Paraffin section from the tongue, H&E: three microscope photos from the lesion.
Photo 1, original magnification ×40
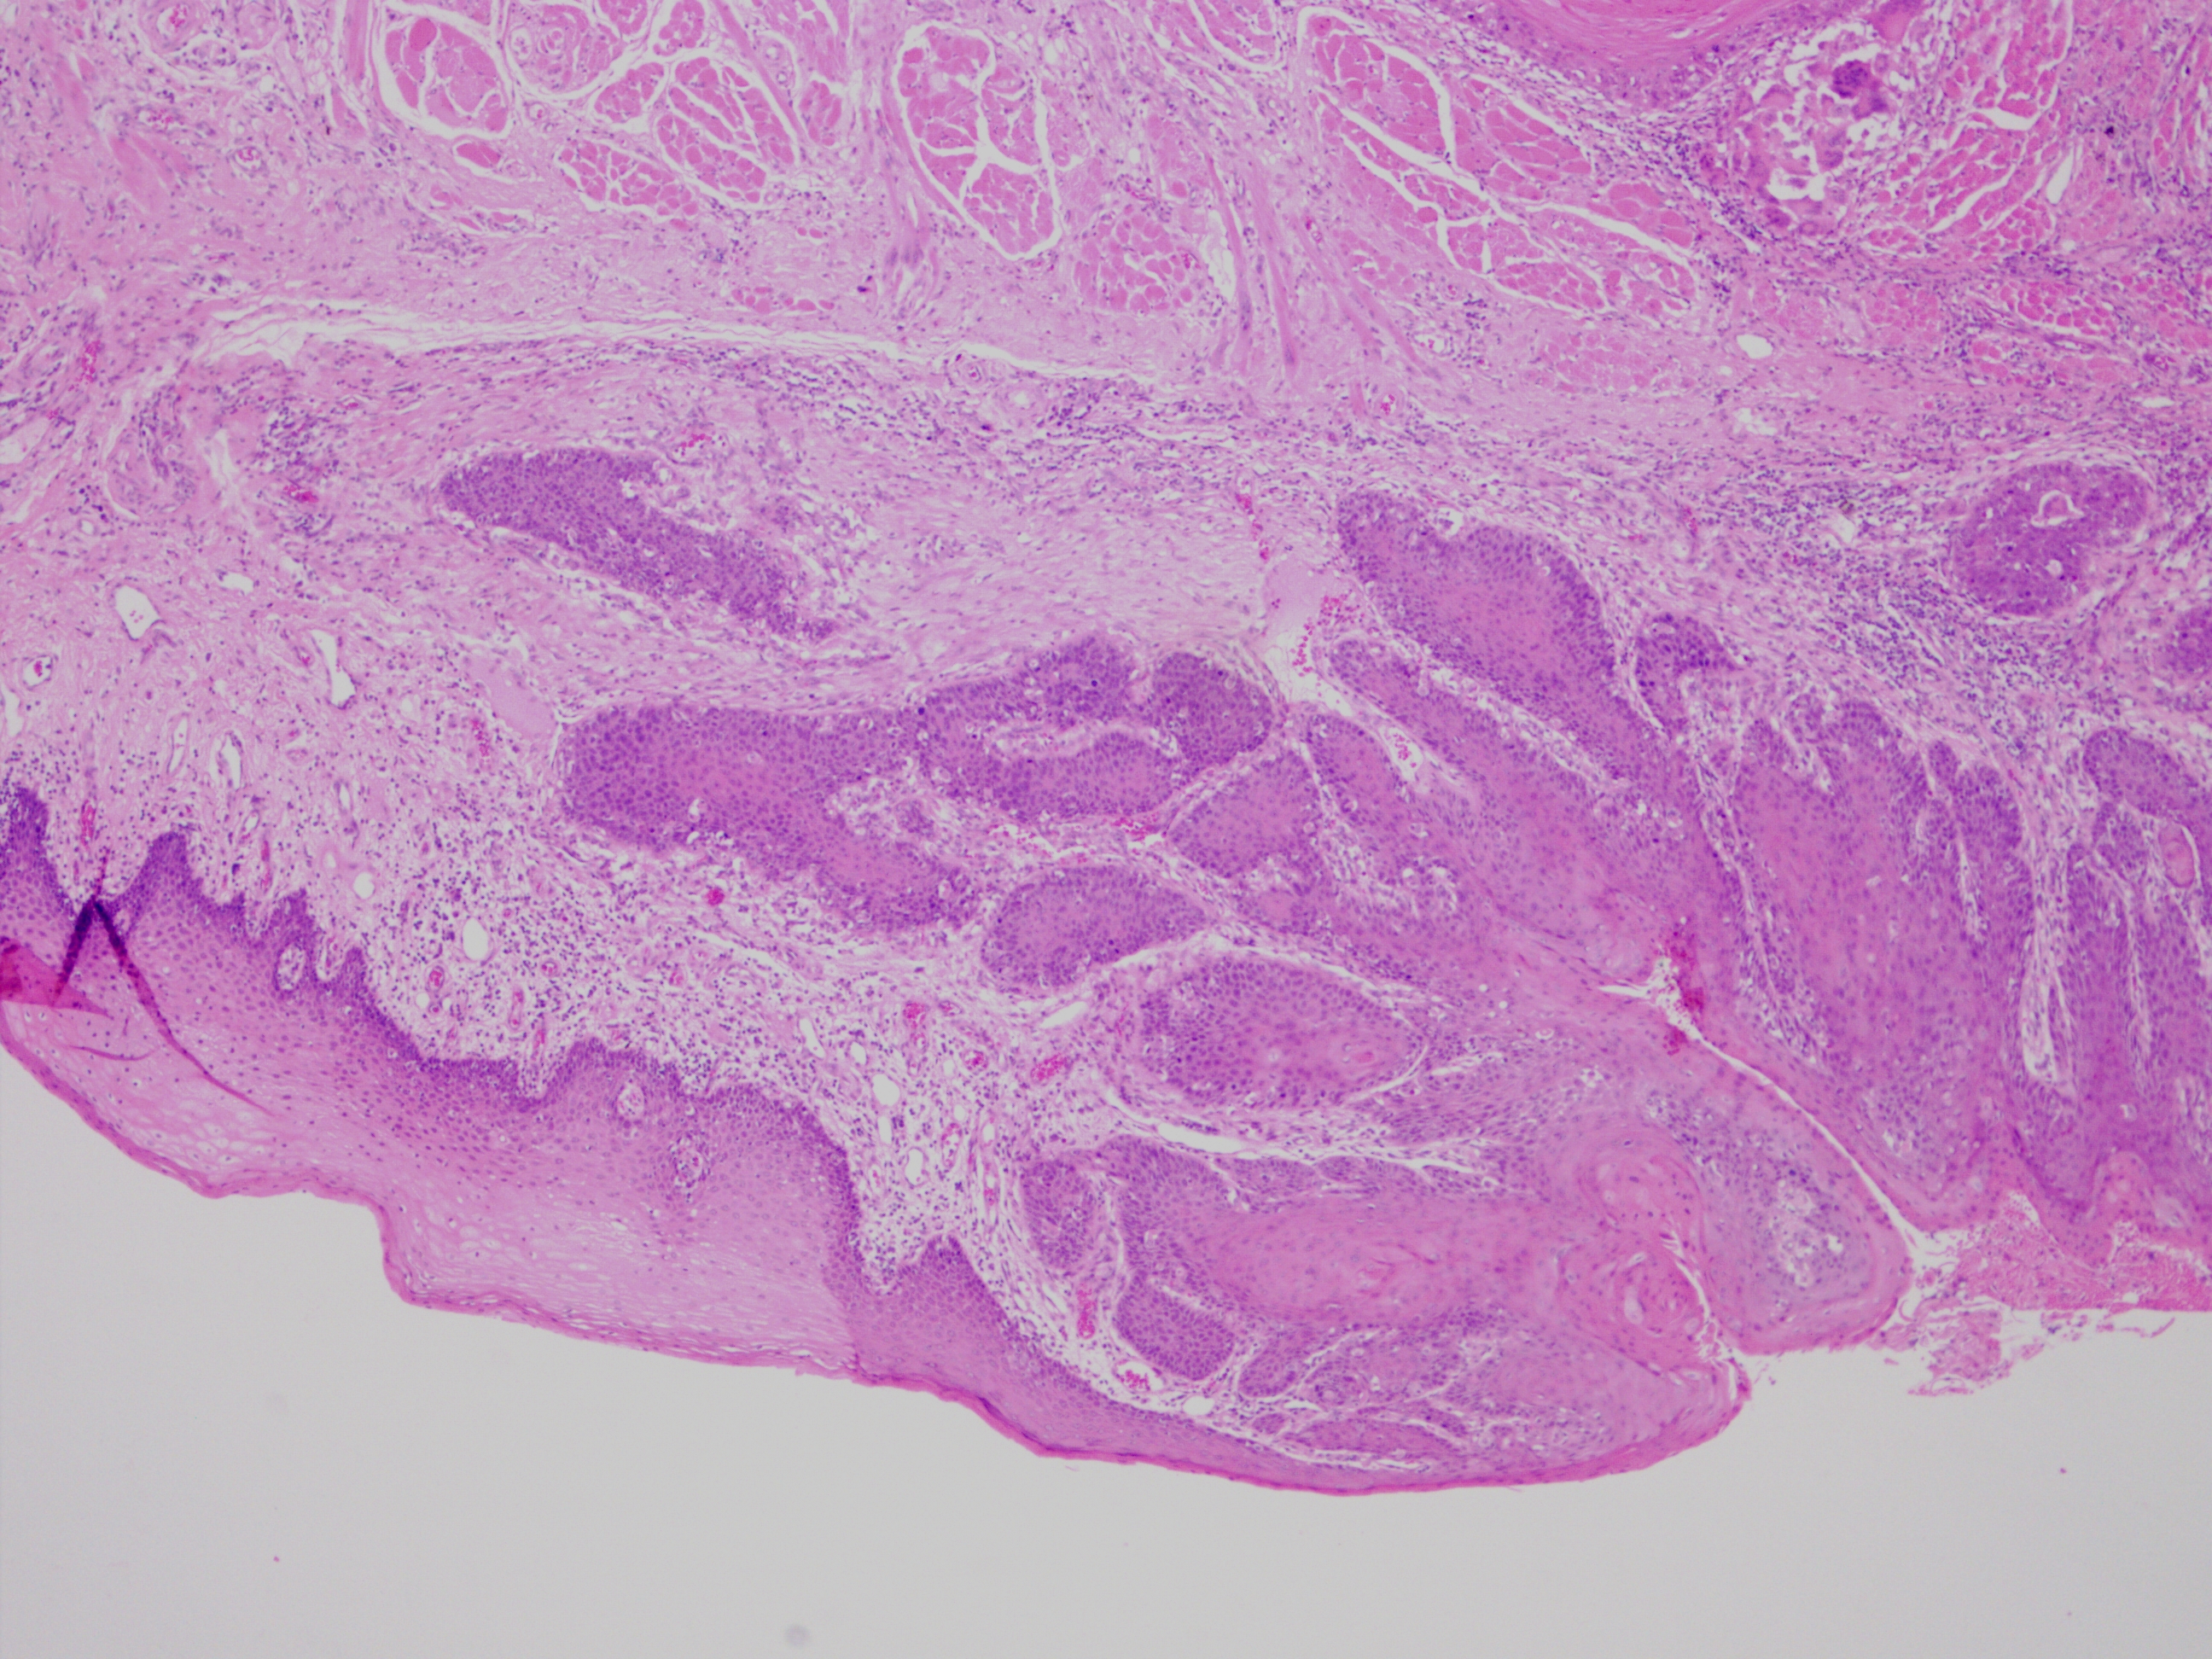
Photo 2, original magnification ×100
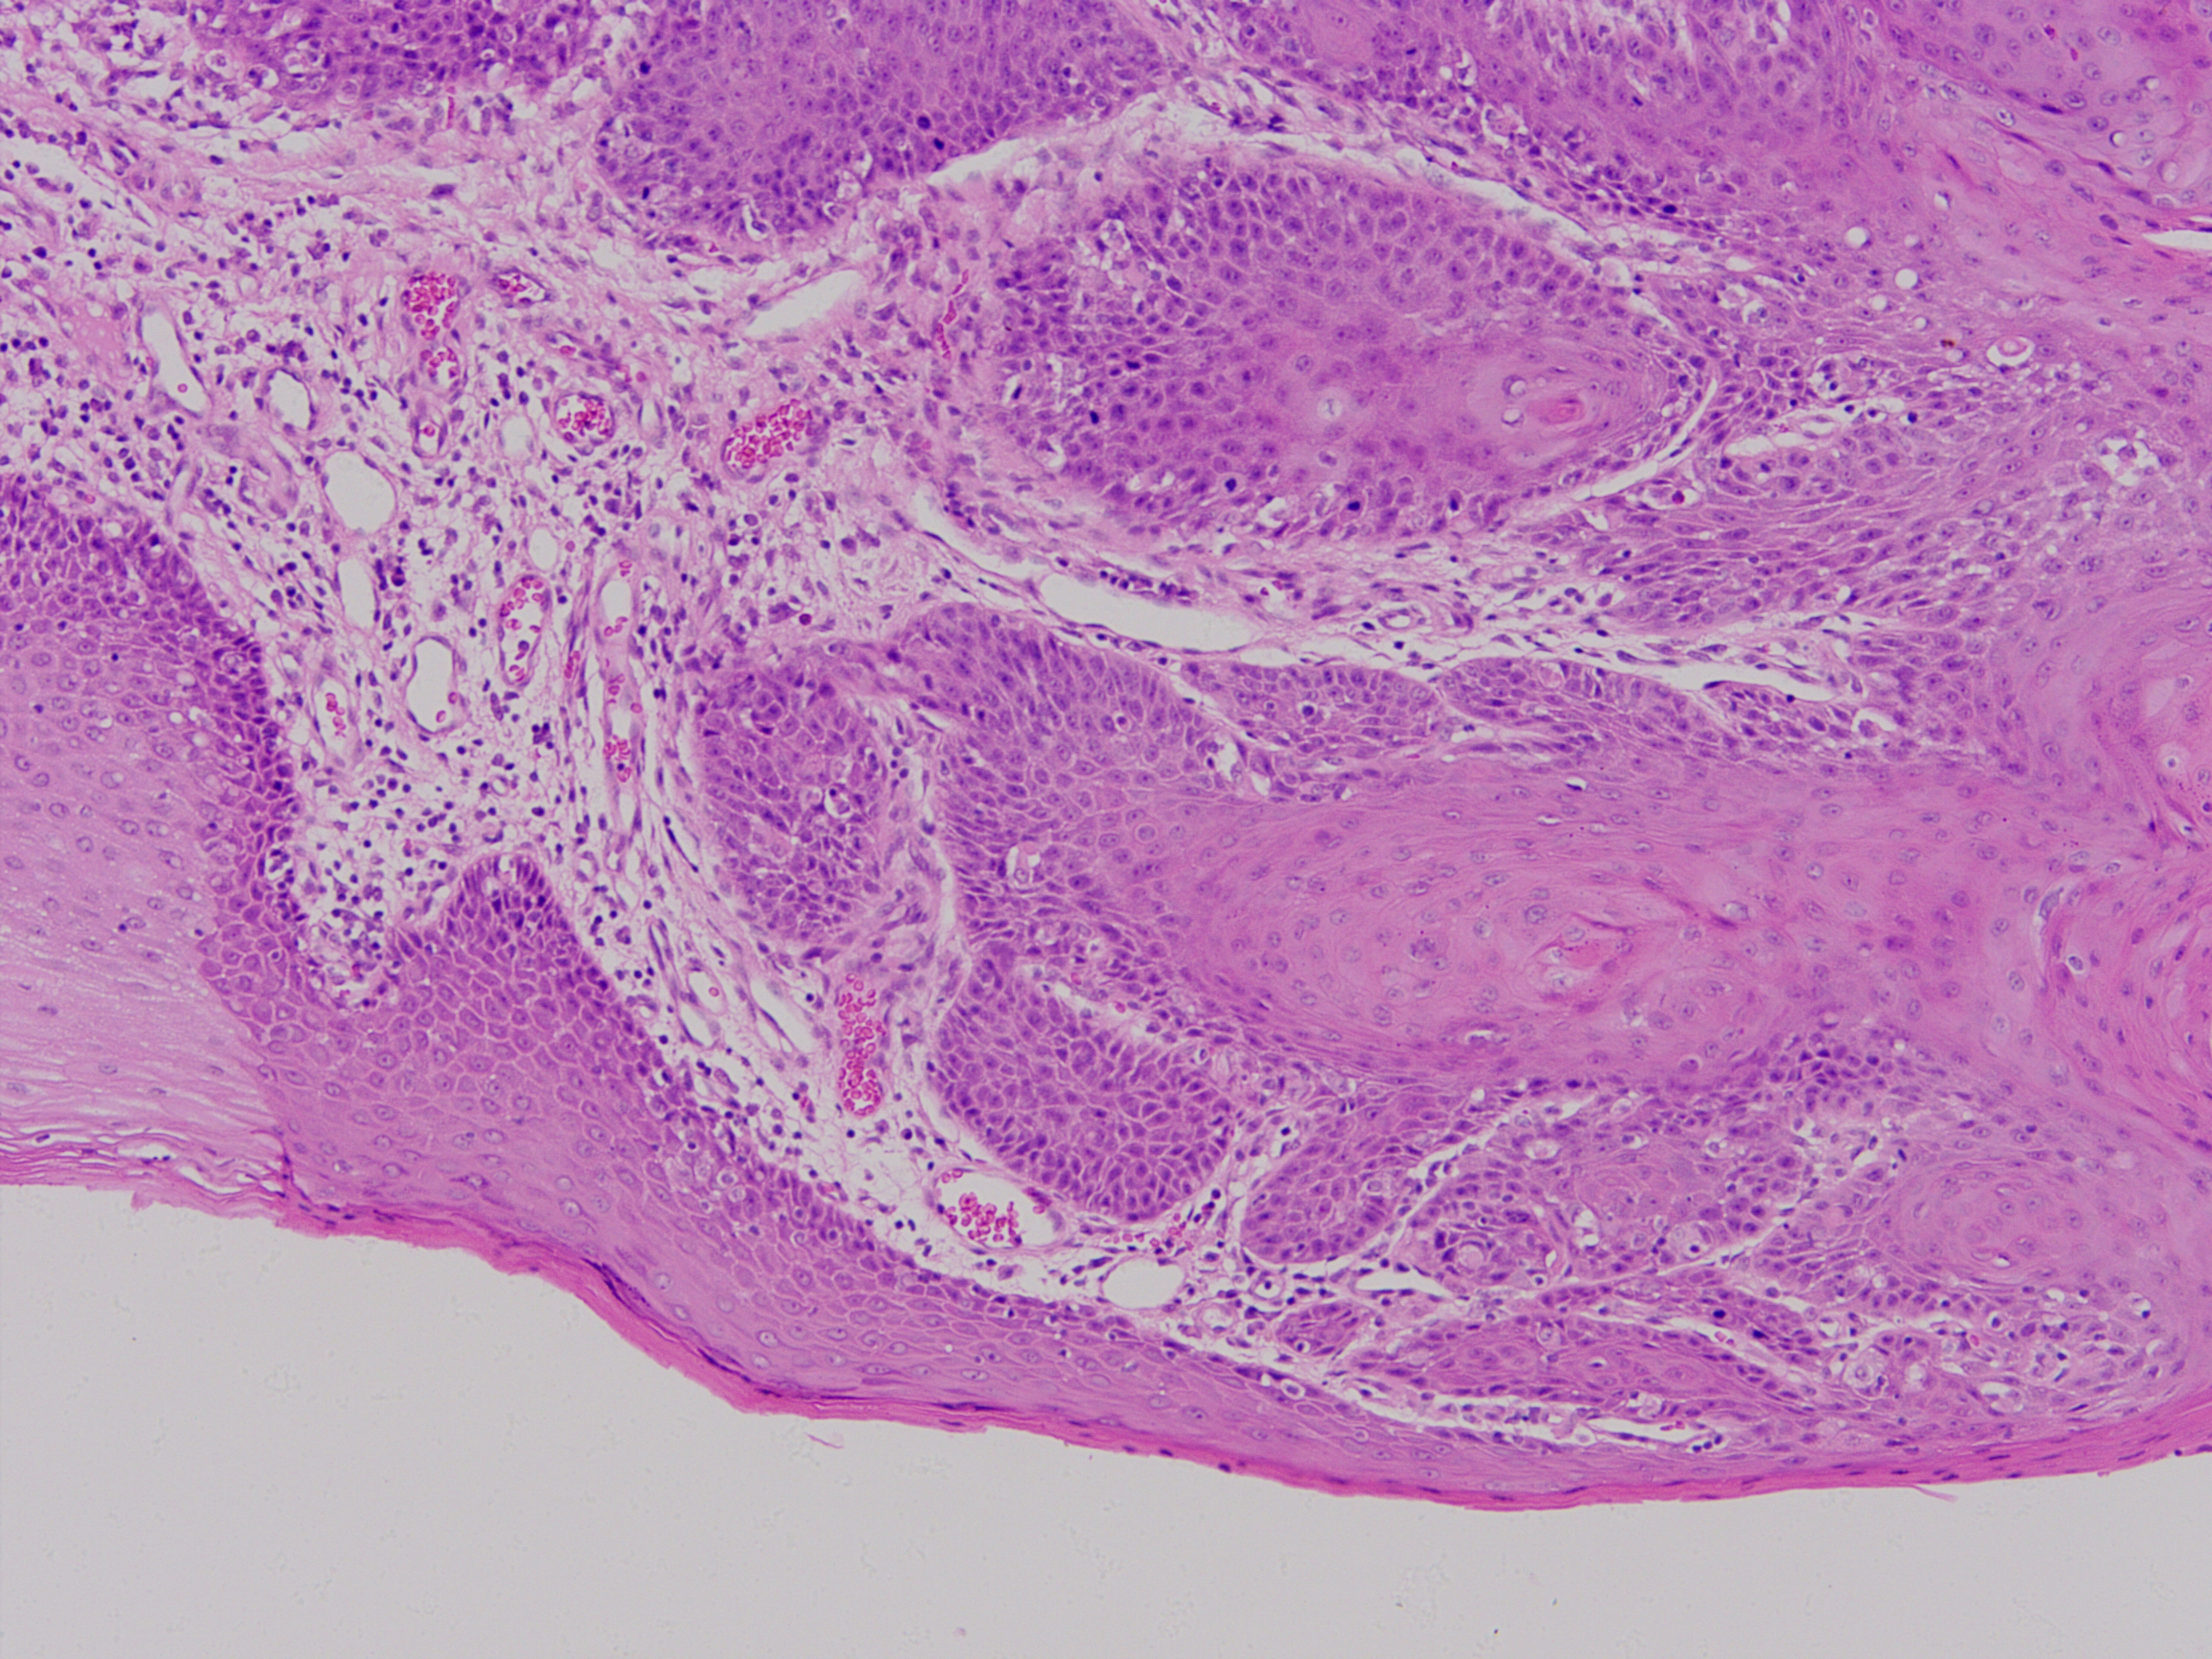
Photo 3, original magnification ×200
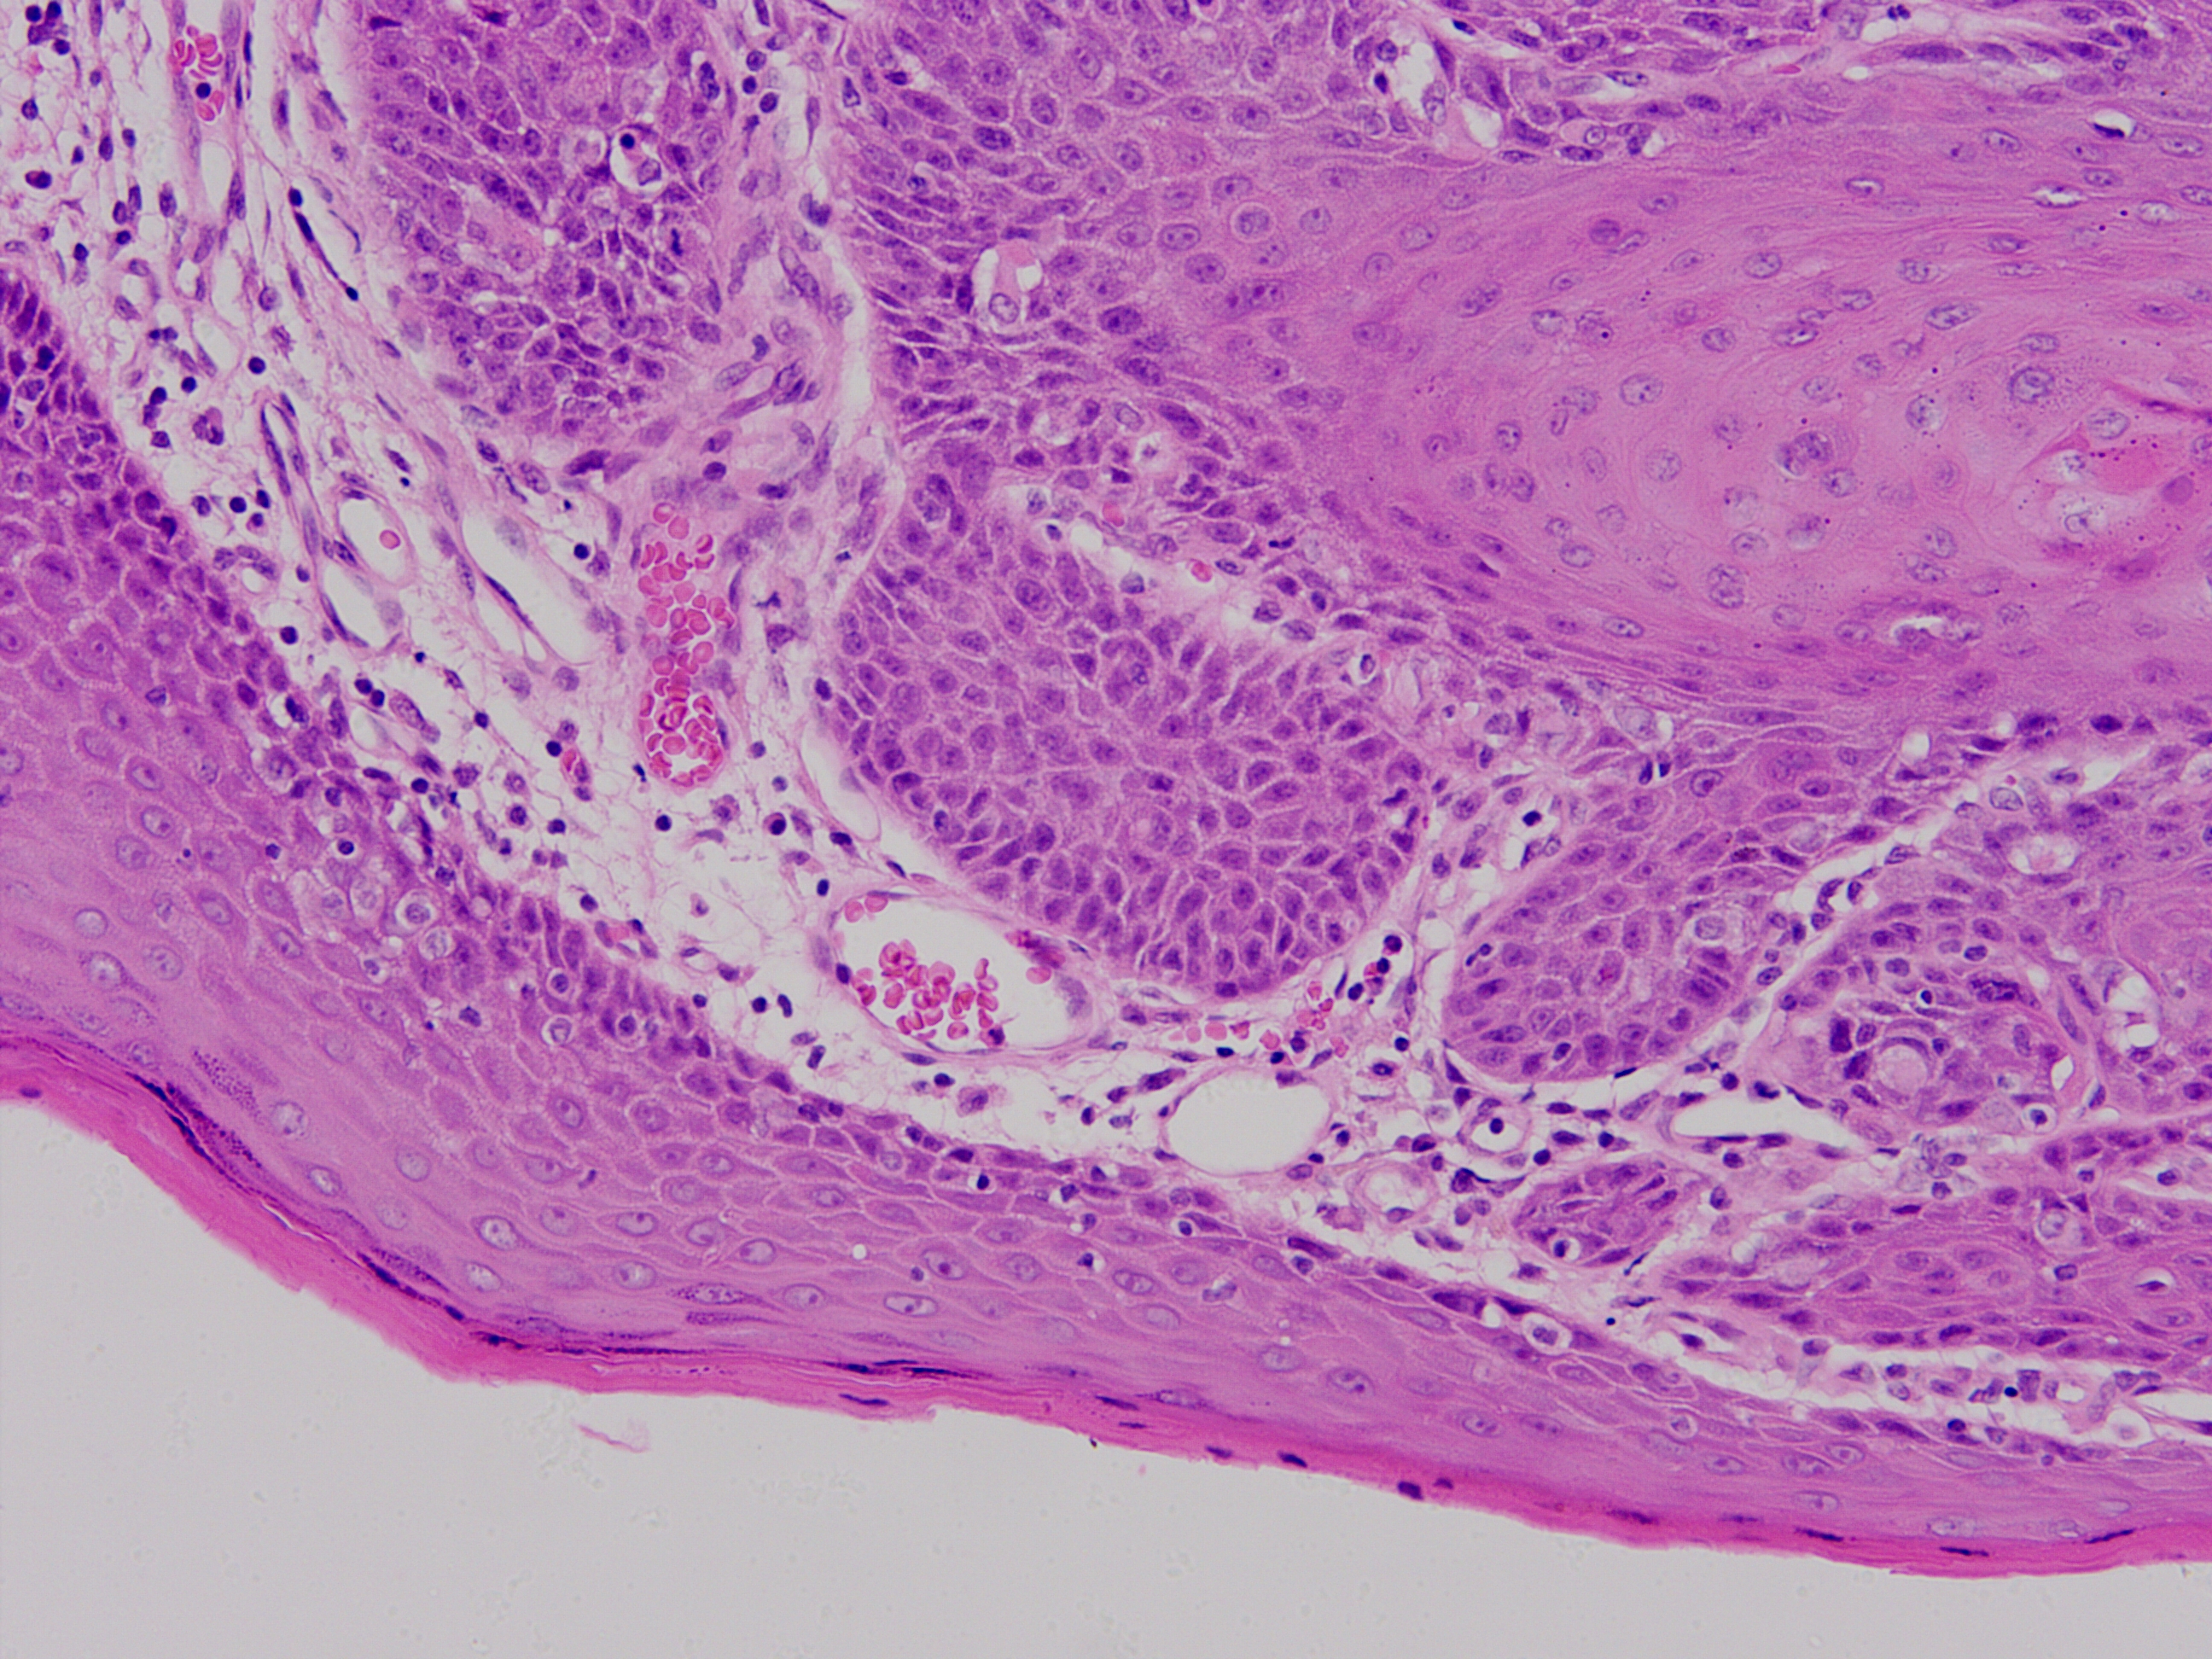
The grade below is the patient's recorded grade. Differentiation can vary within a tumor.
Diagnosis: oral squamous cell carcinoma
Histologic grade: well differentiated